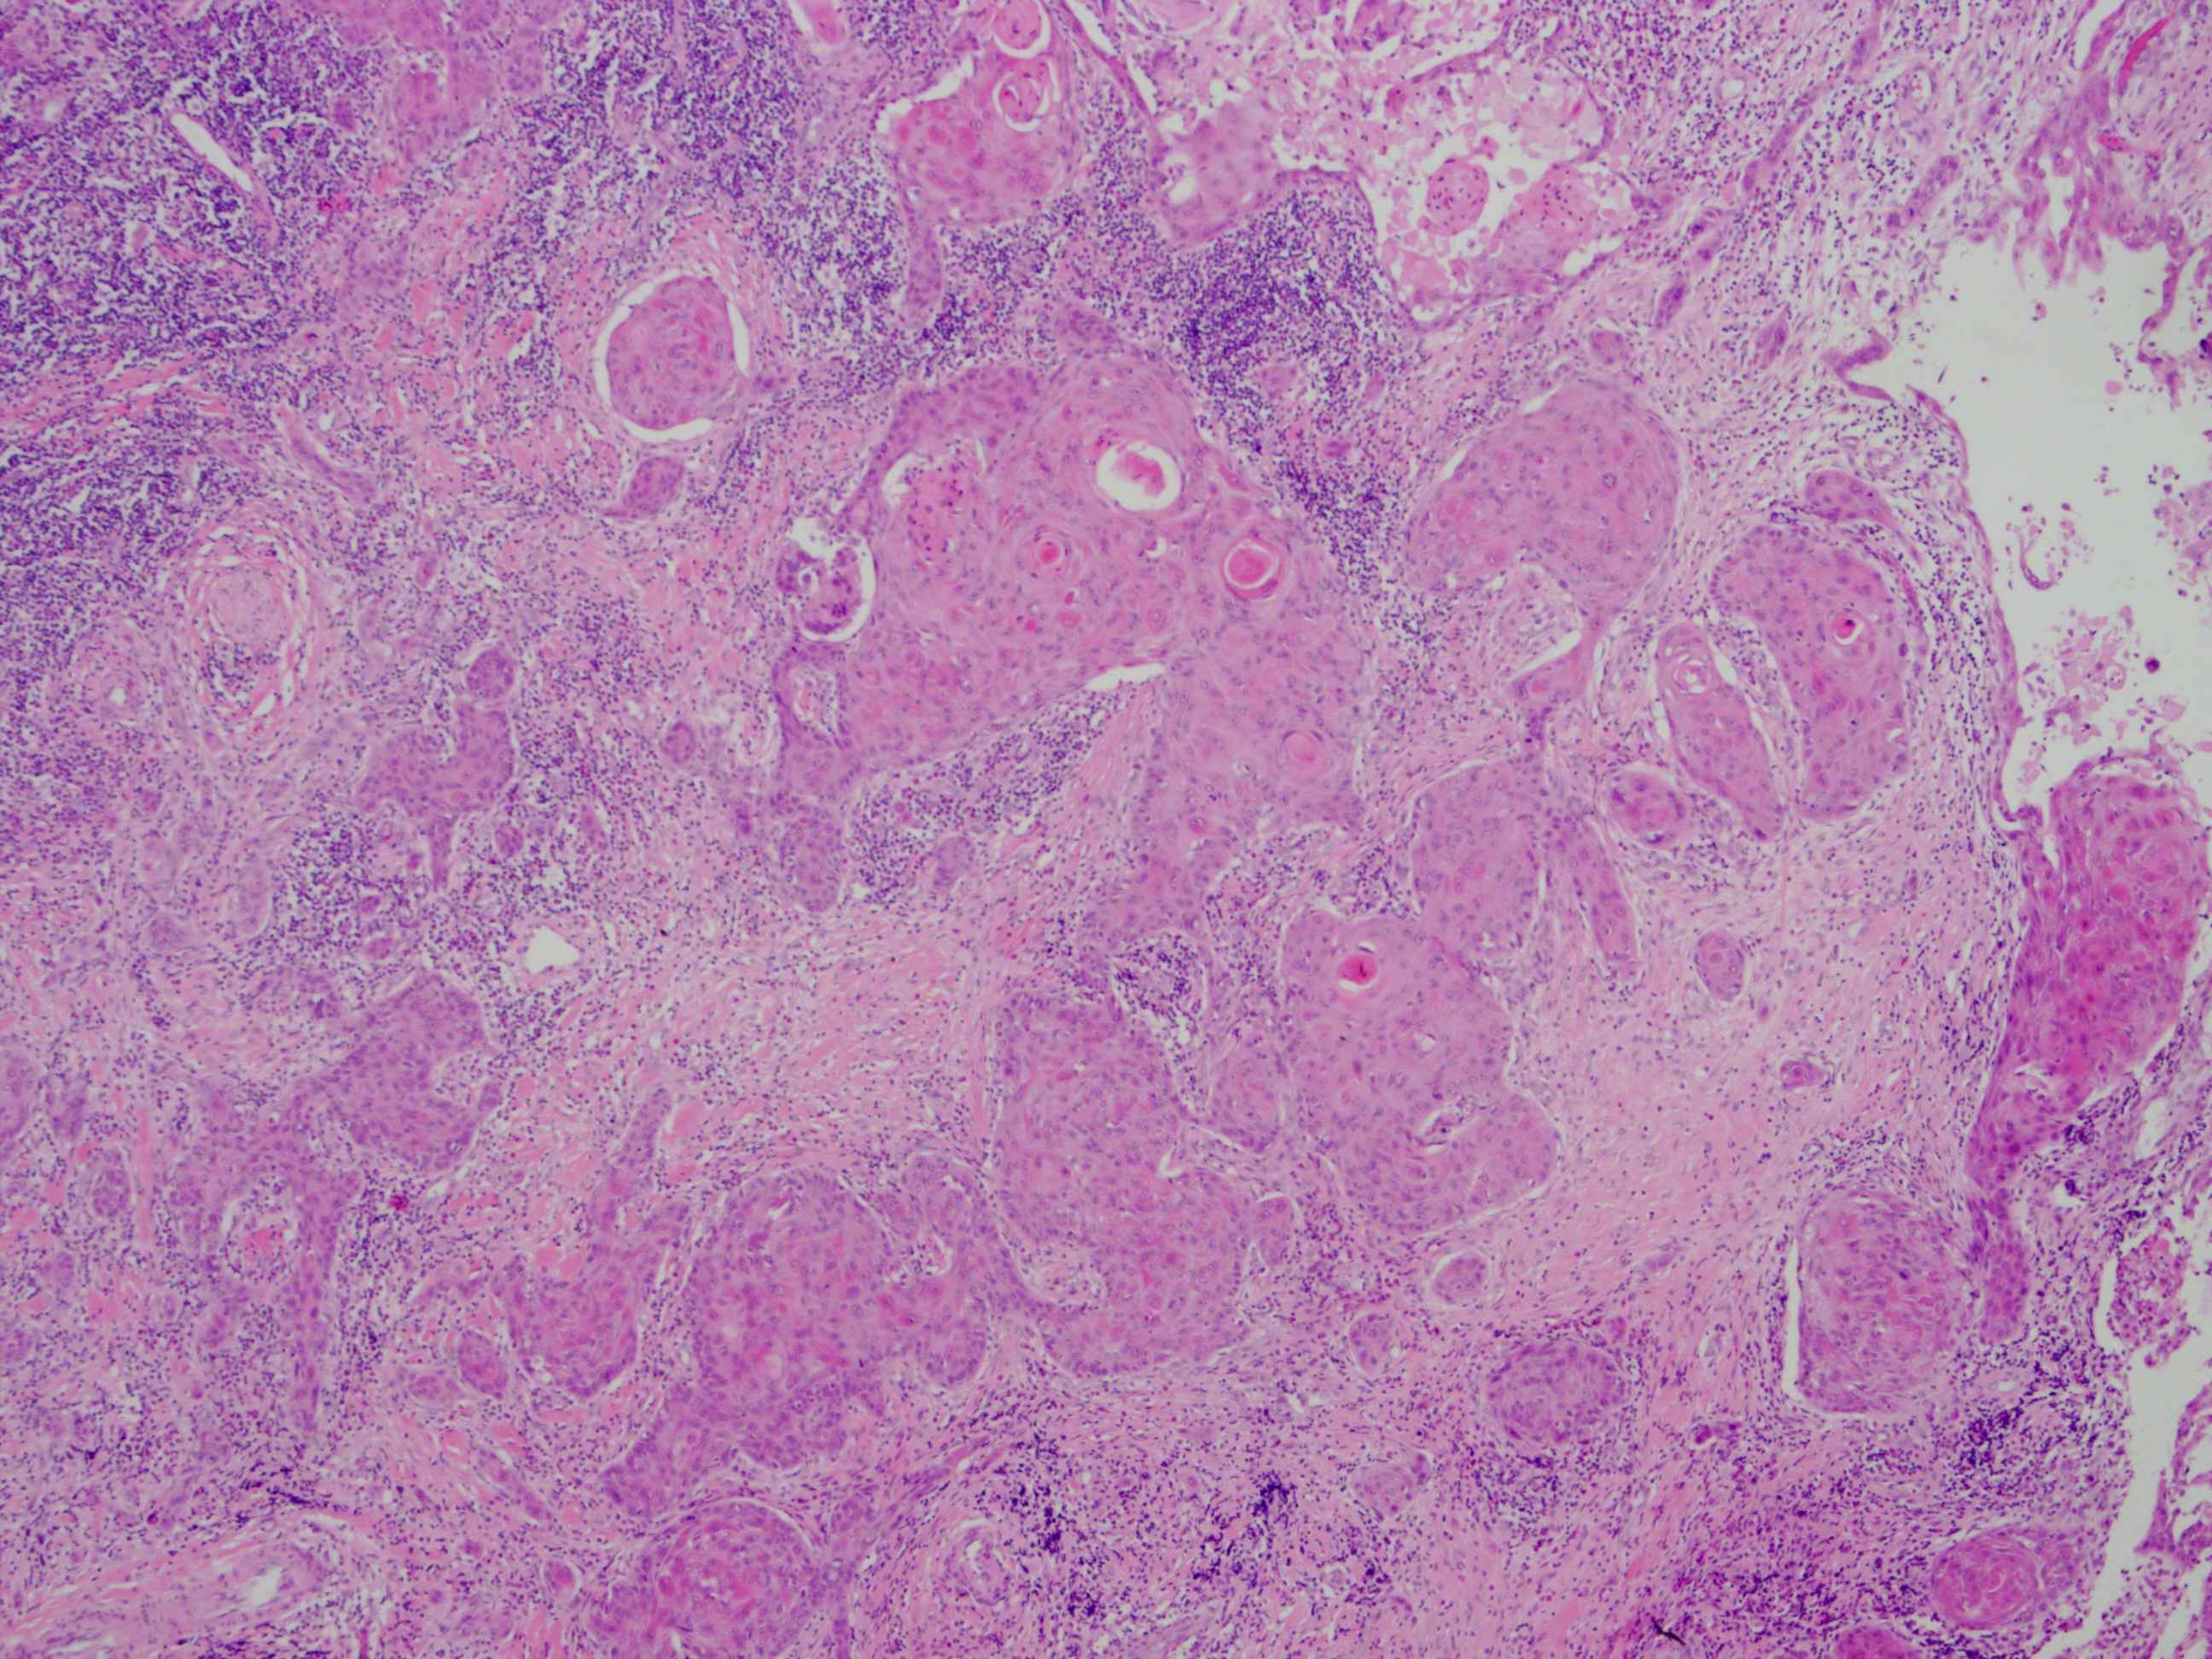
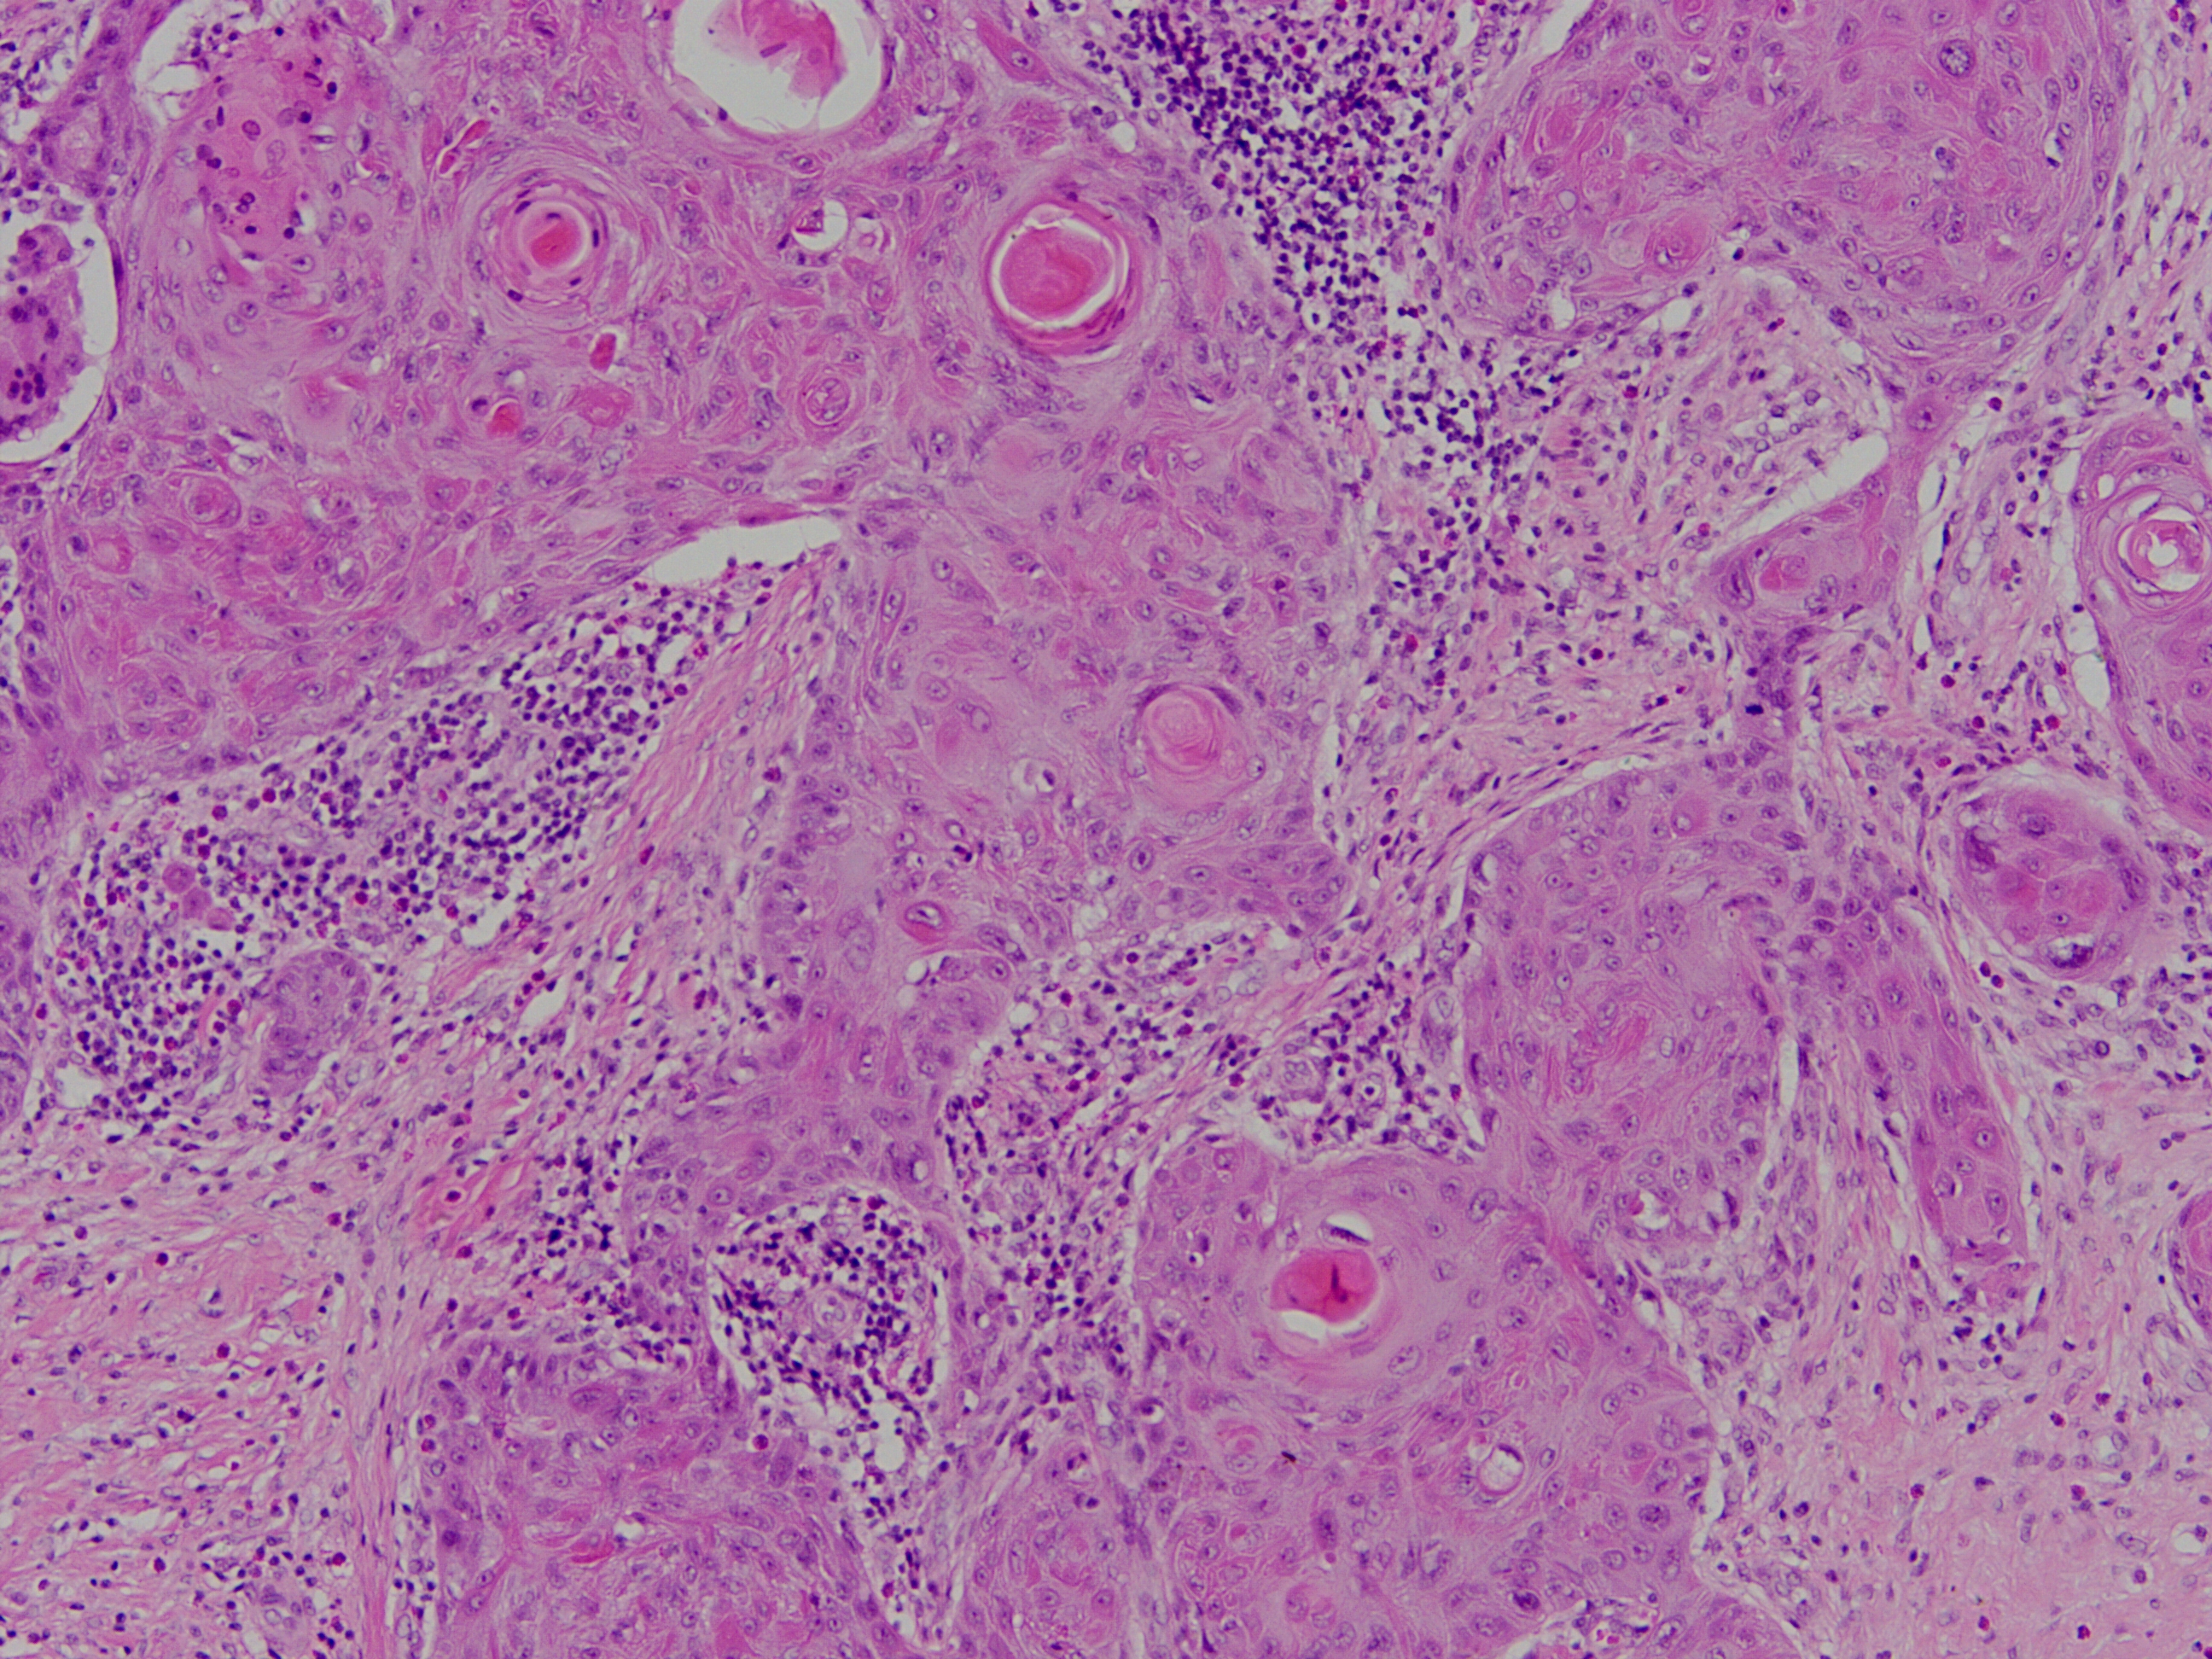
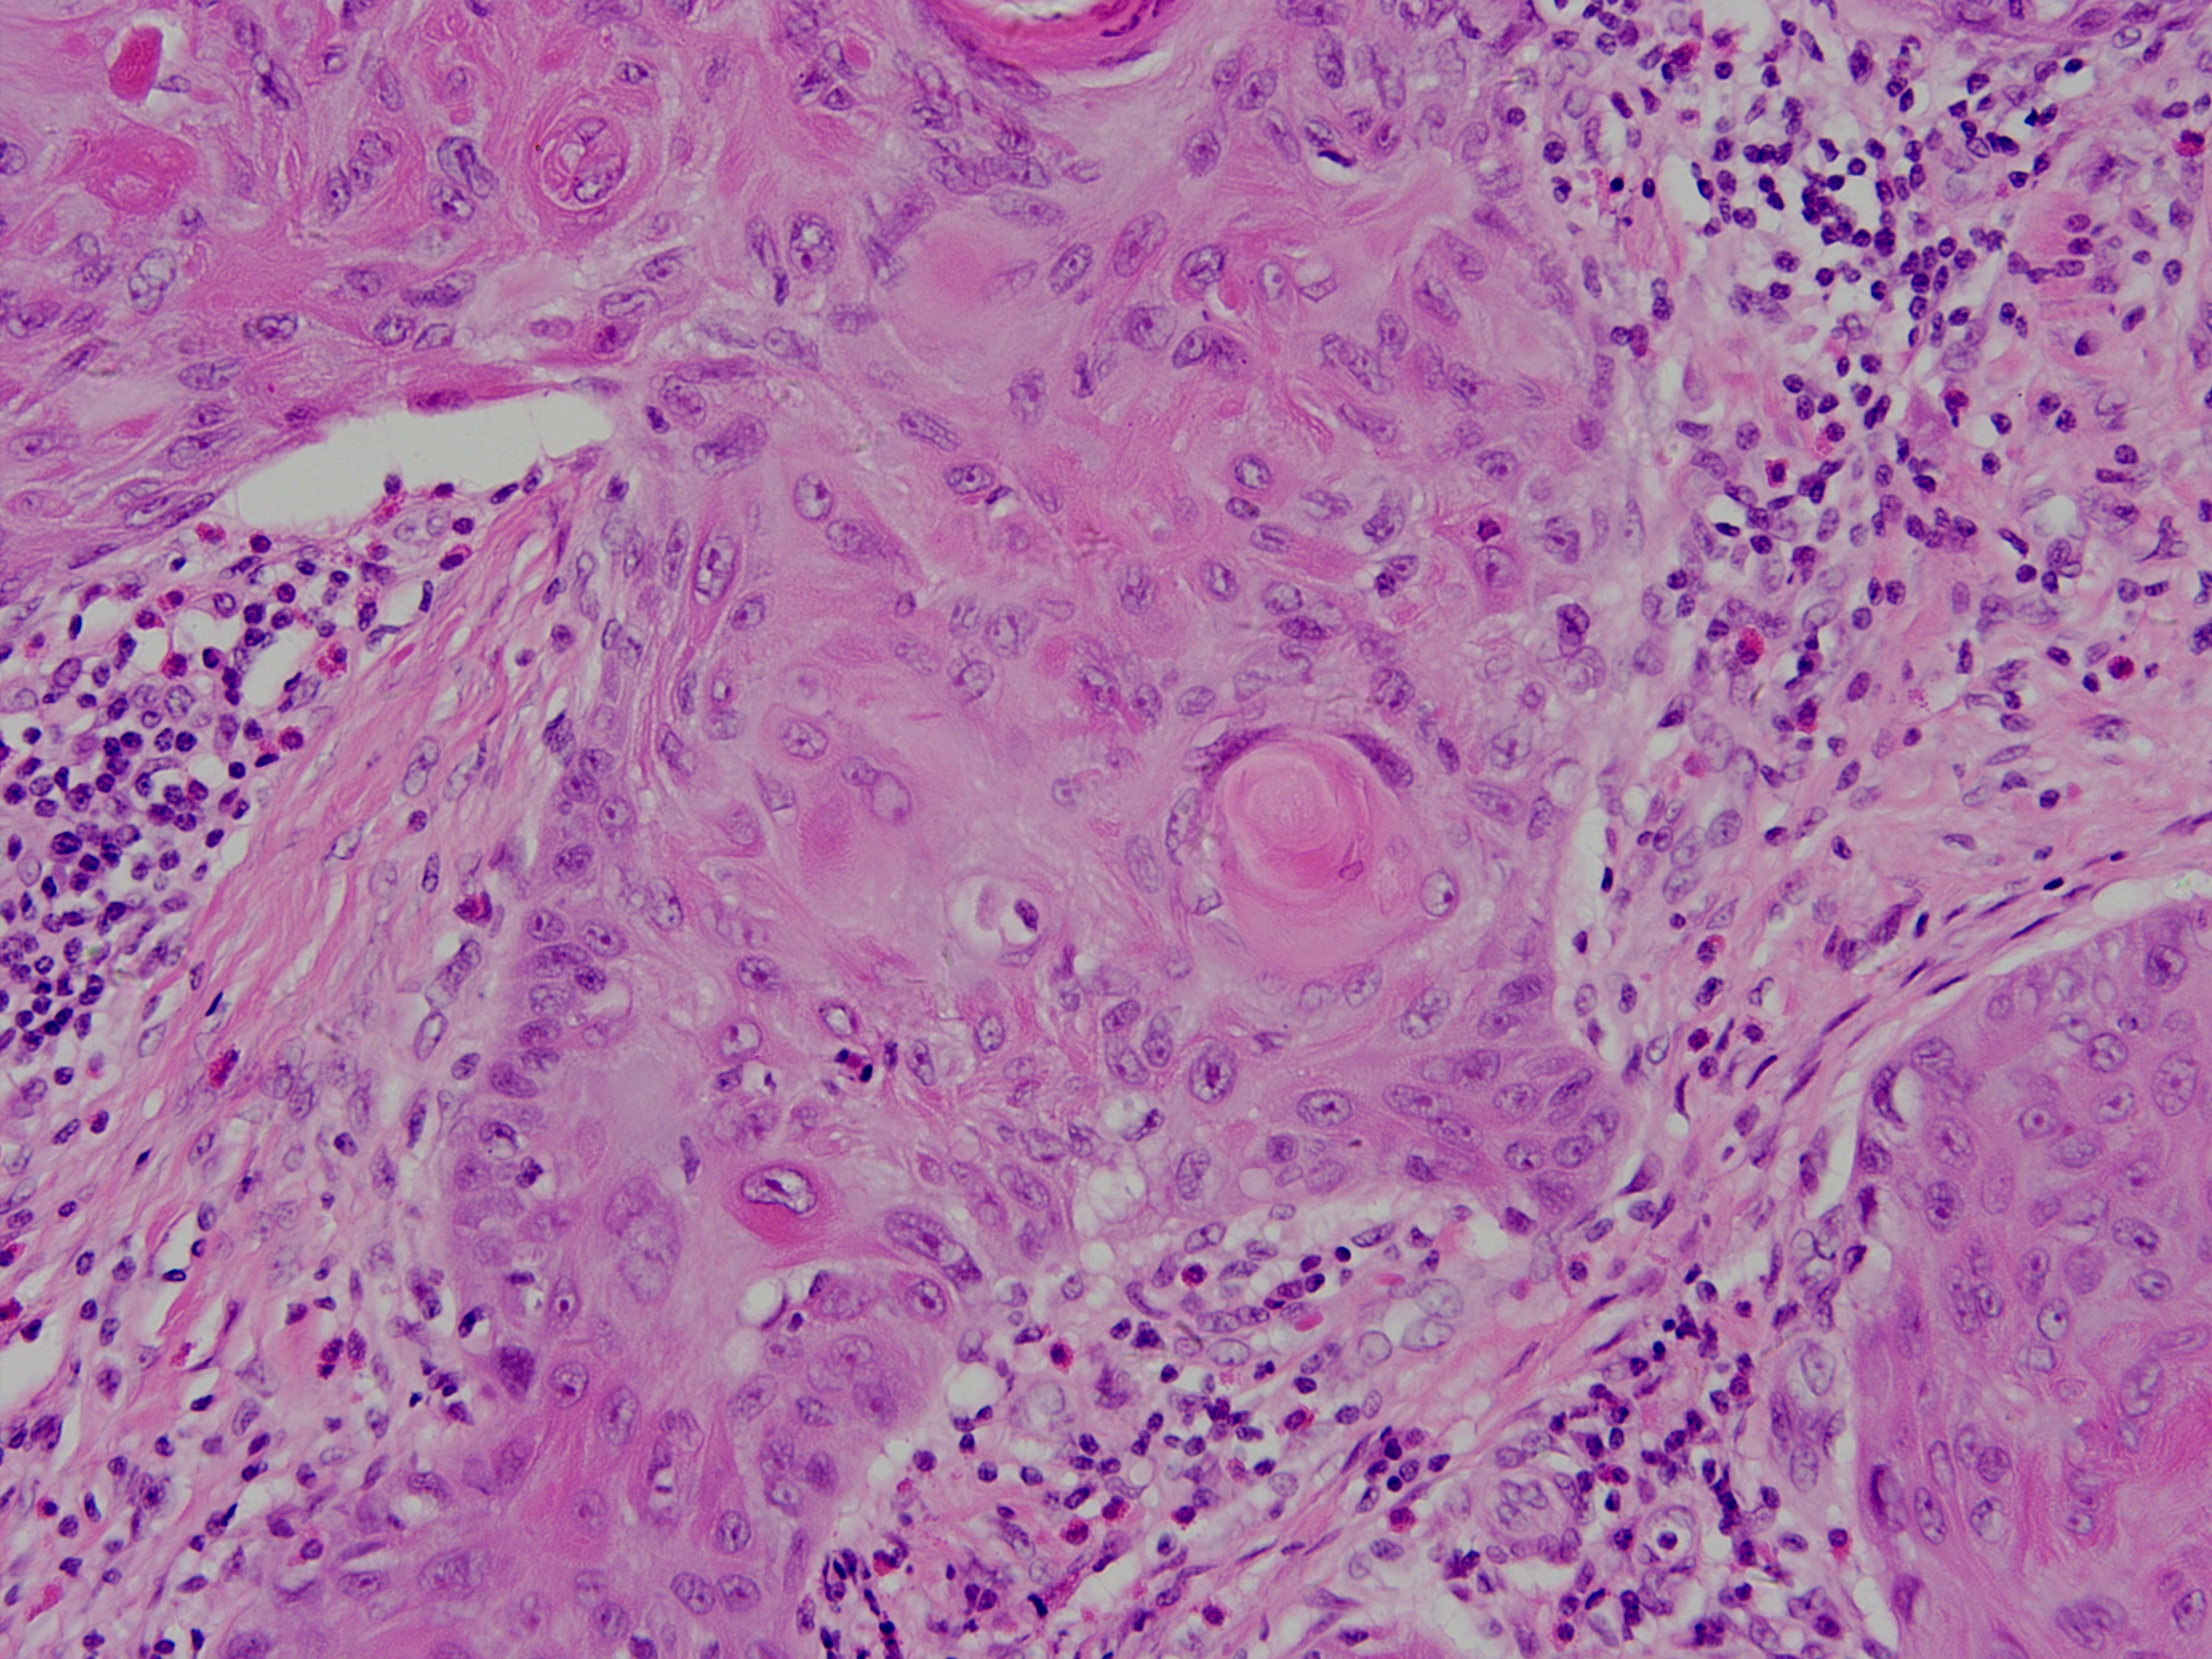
Histology of a lesion of the gingiva or jaw (H&E). The pathologist photographed the tumor core at ×40, ×100 and ×200, in that order.
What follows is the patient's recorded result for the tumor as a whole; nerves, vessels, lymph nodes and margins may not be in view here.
Diagnosis: squamous cell carcinoma
Histologic grade: moderately differentiated
Perineural invasion (PNI): recorded
Vascular invasion: recorded
Metastasis to head and neck lymph nodes: recorded
Surgical margin: negative